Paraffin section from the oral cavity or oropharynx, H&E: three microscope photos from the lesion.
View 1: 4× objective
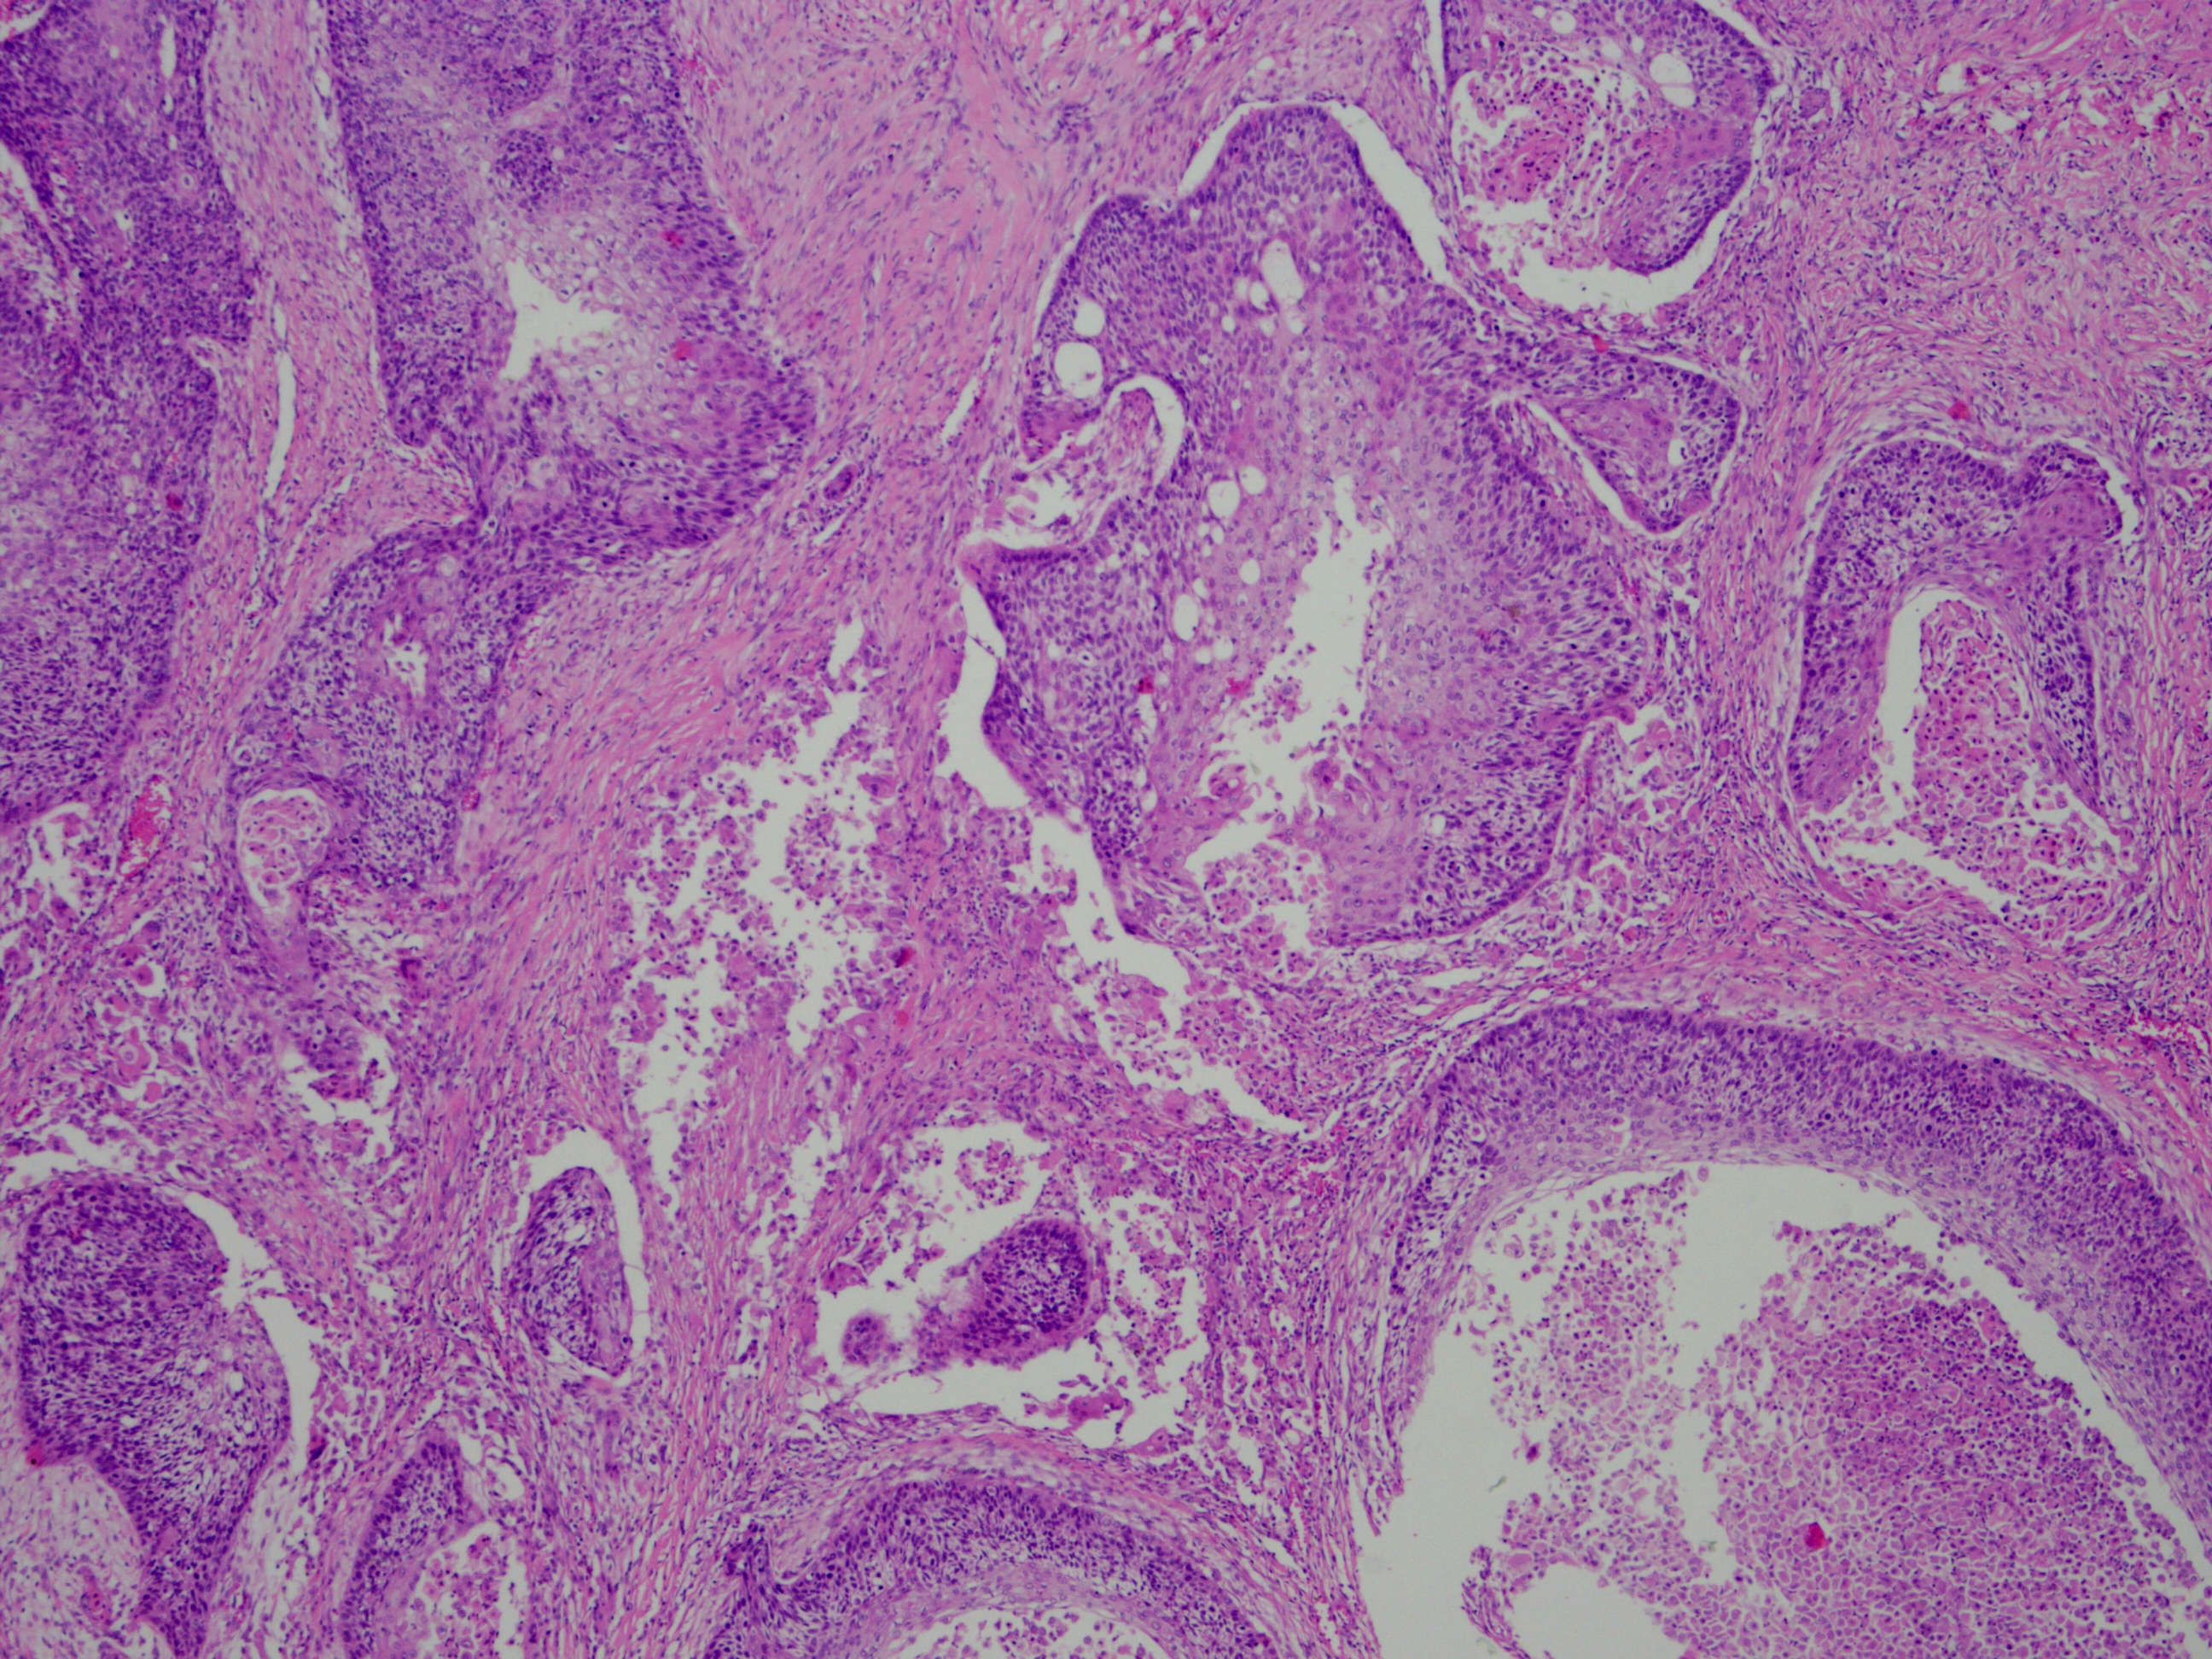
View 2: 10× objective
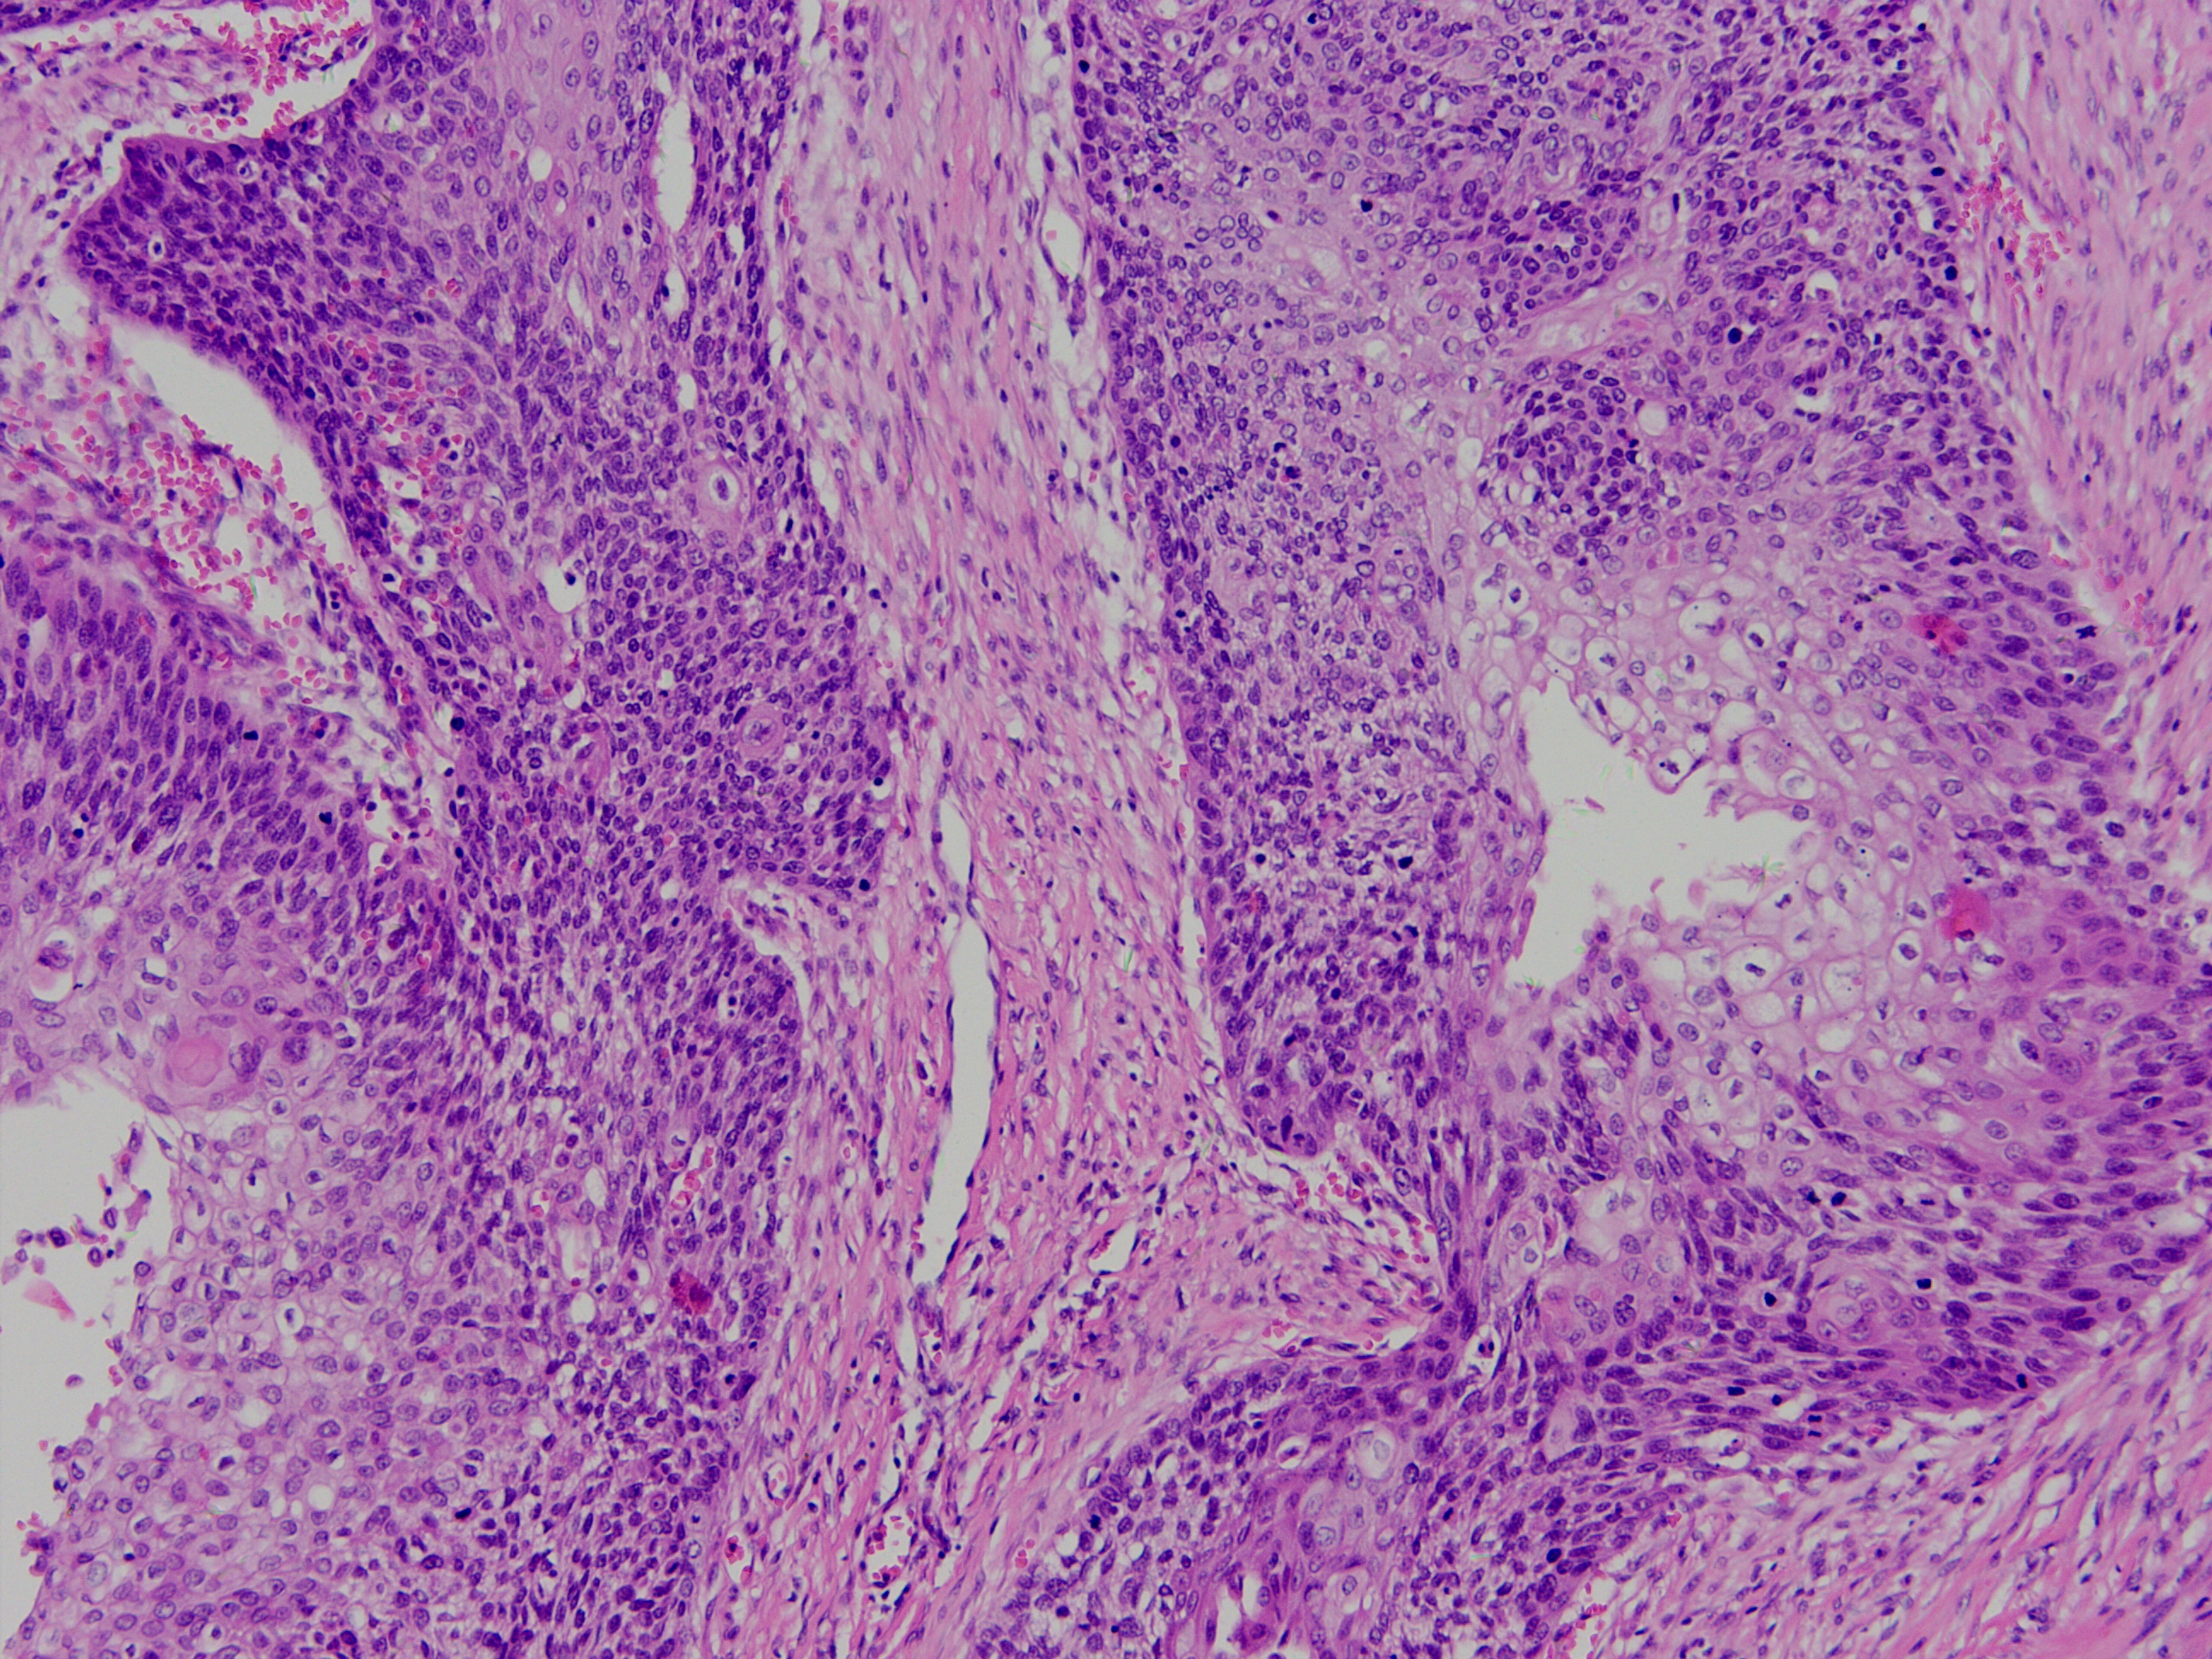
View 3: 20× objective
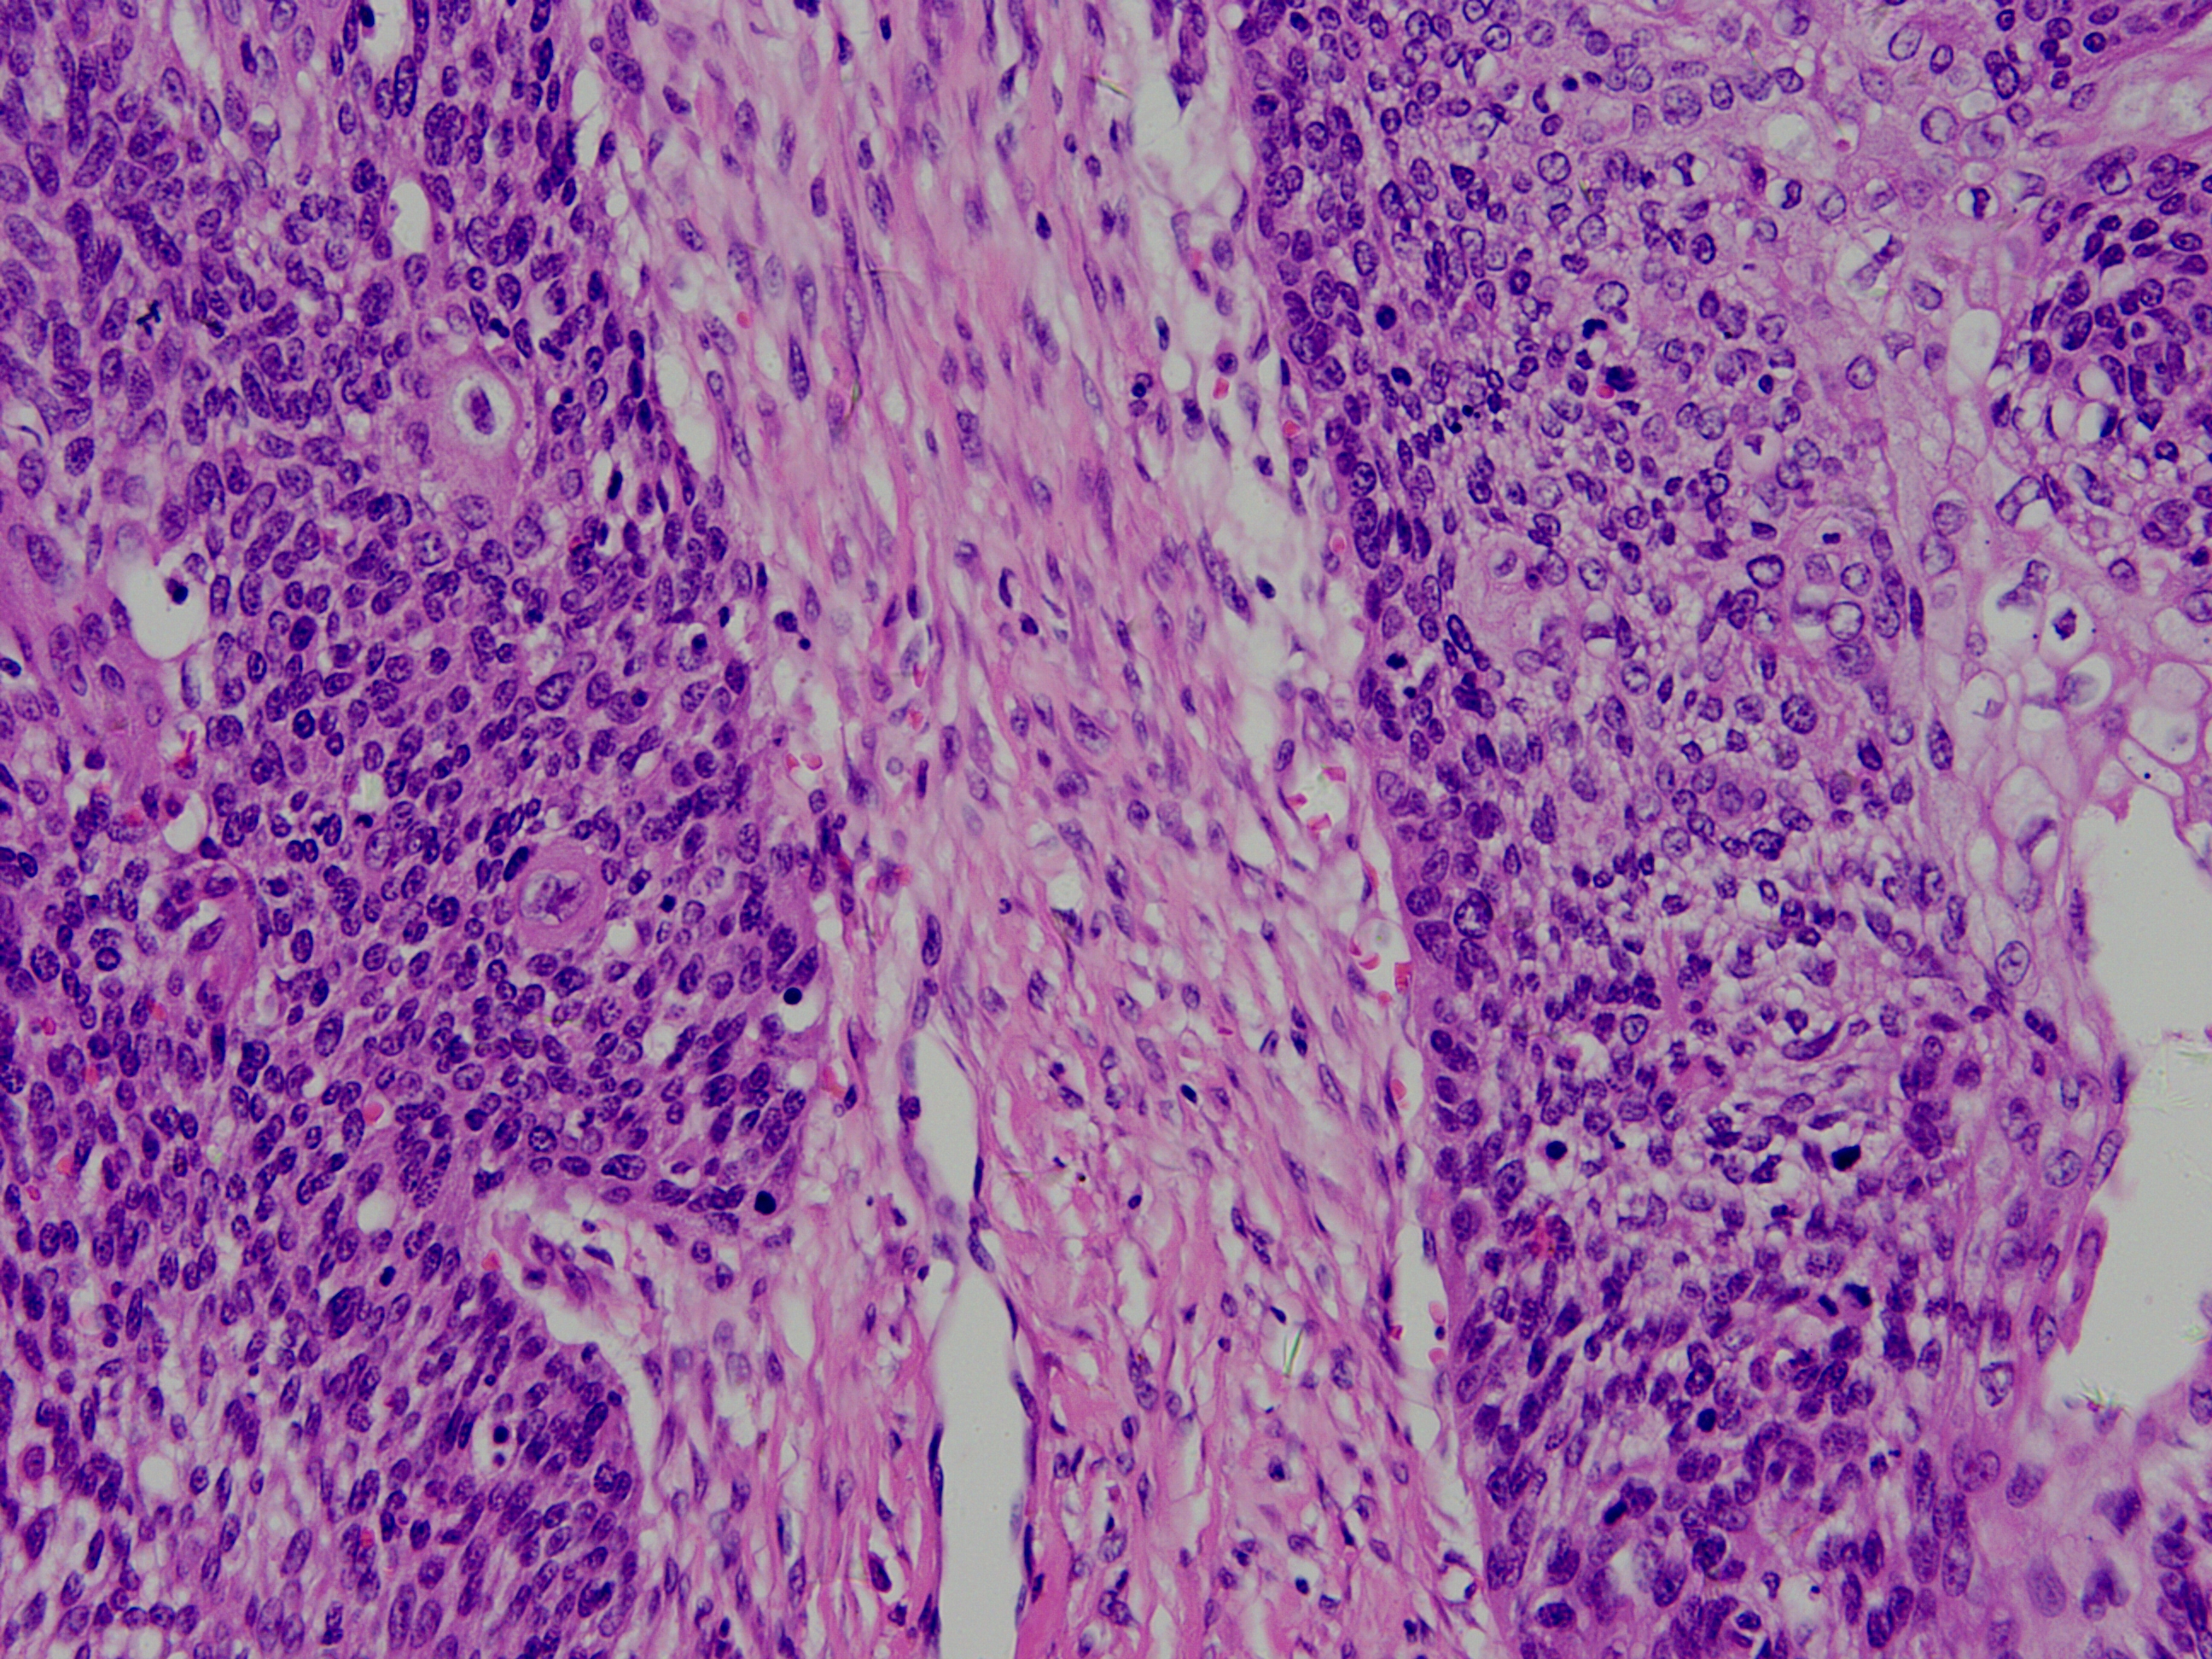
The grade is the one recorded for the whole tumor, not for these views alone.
The tumor was diagnosed as well differentiated squamous cell carcinoma of the oral cavity or oropharynx.